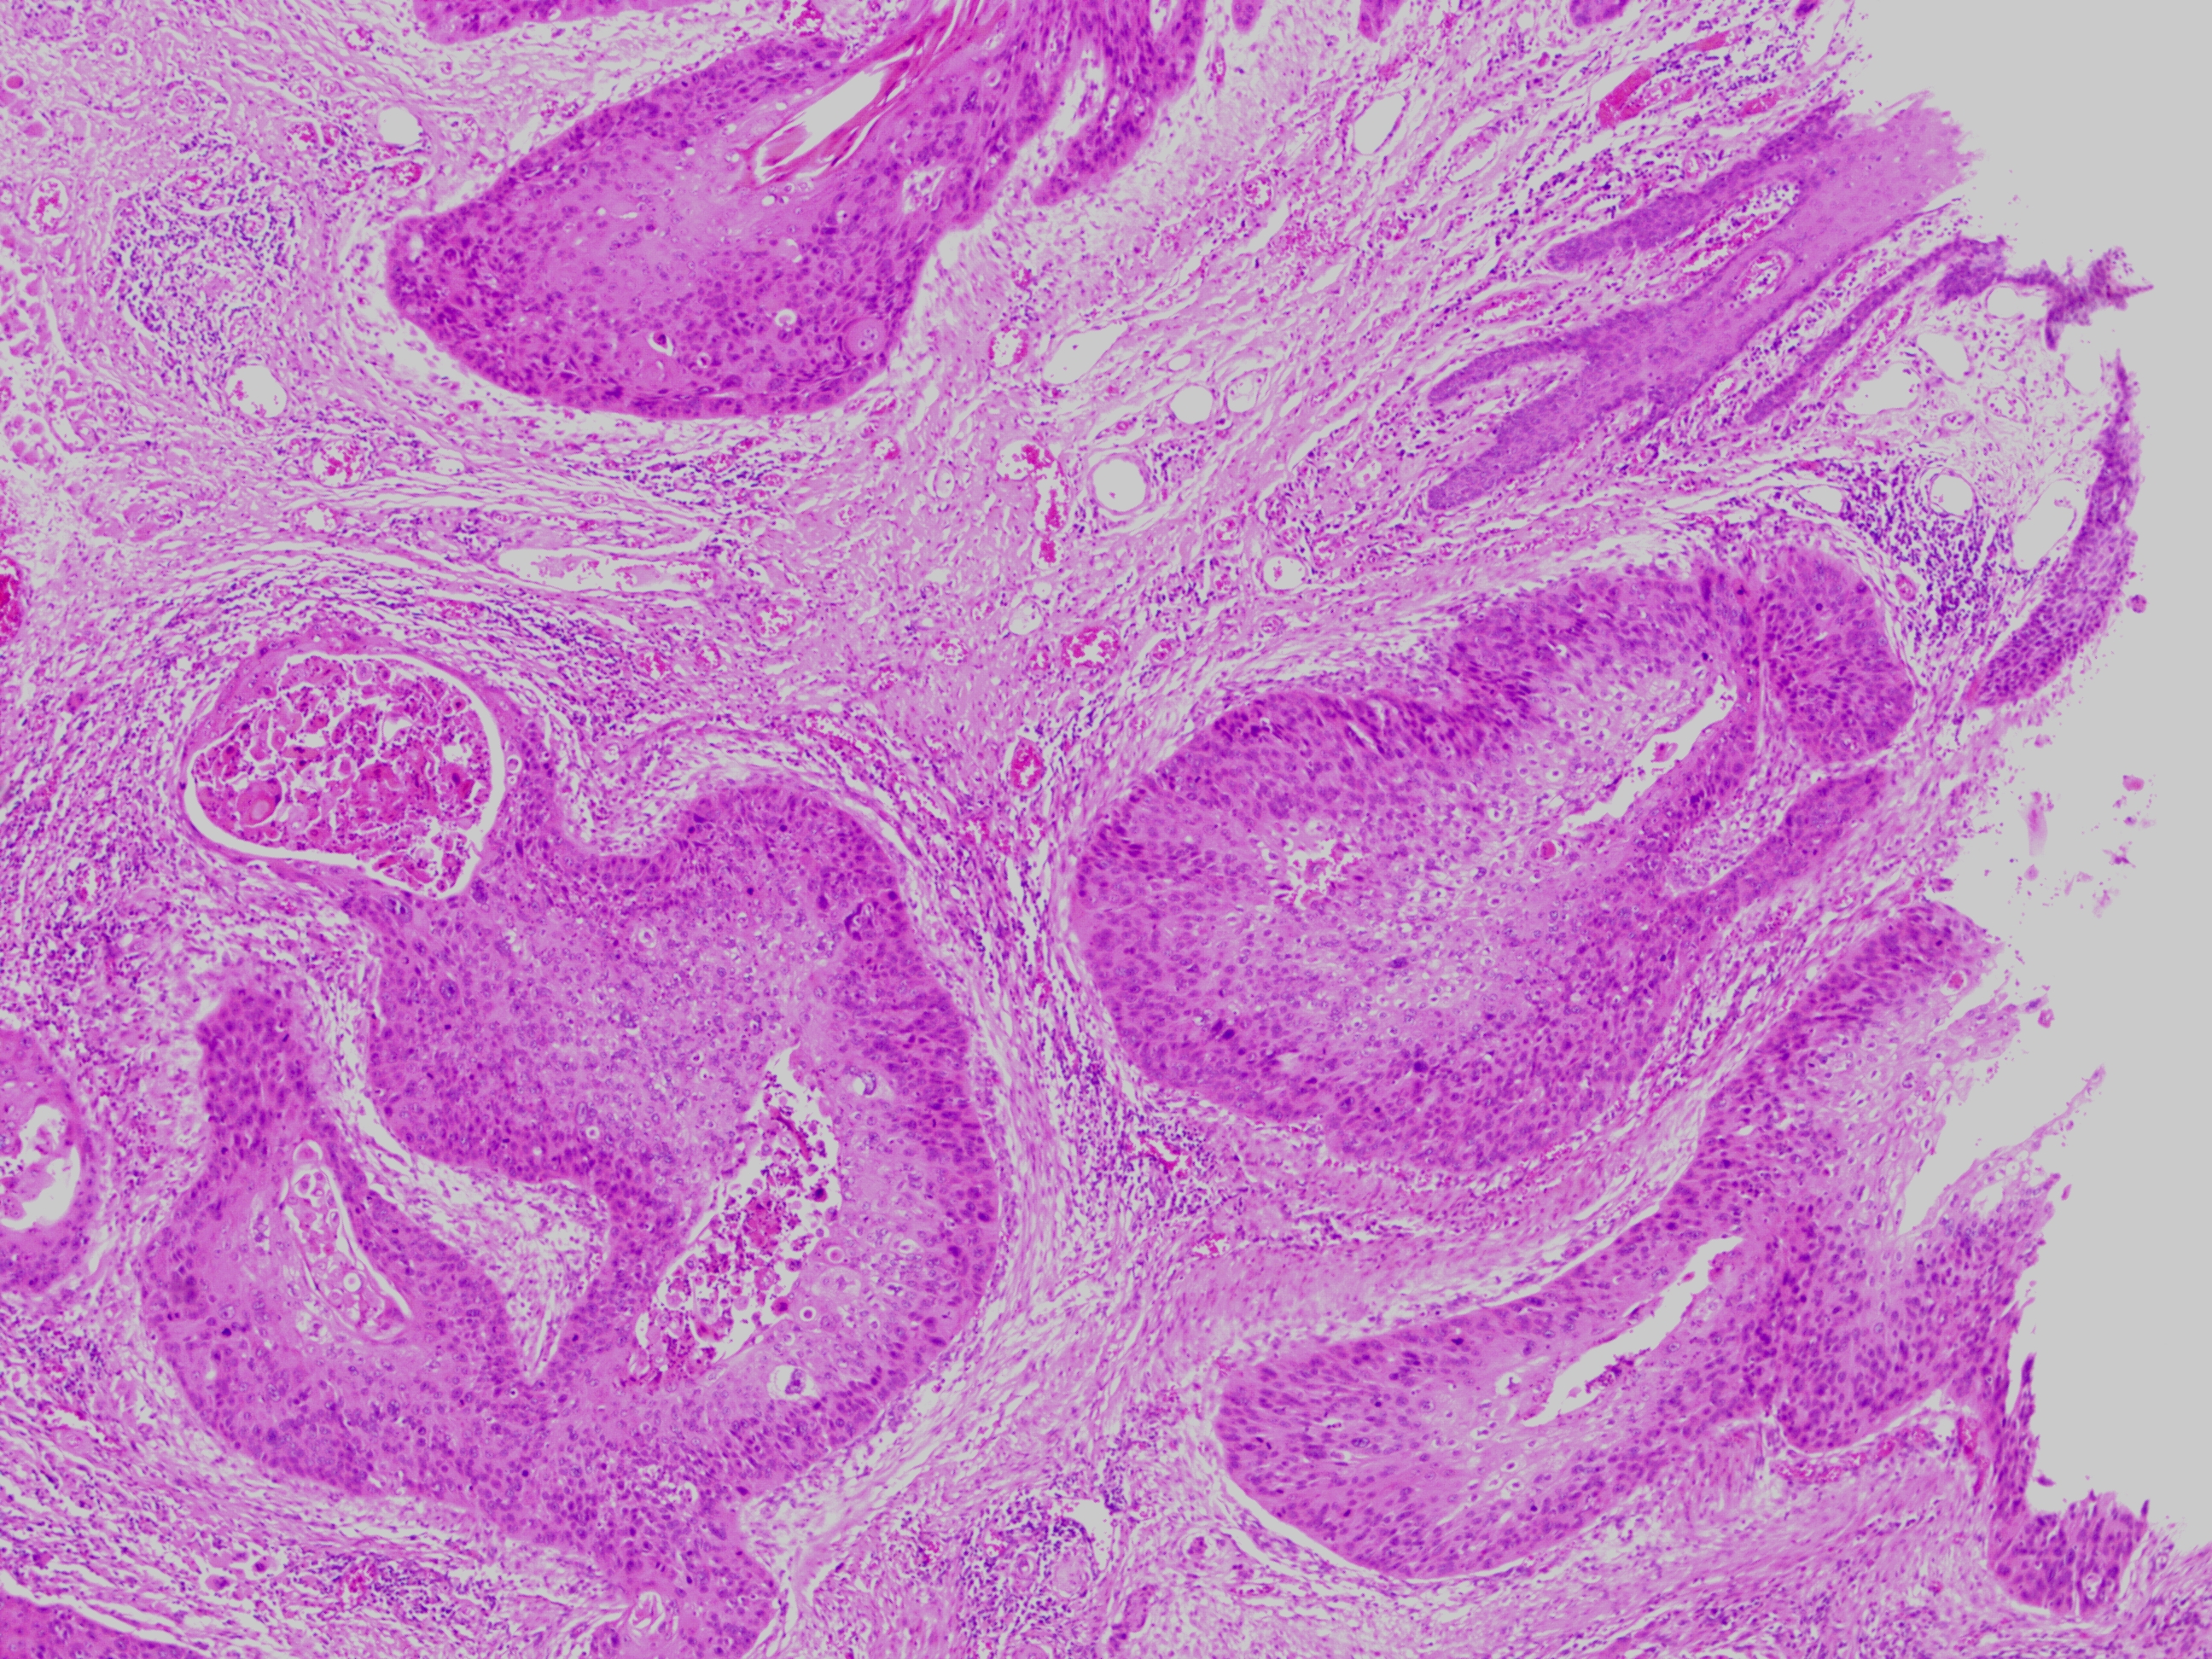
(H&E, total magnification 40×)
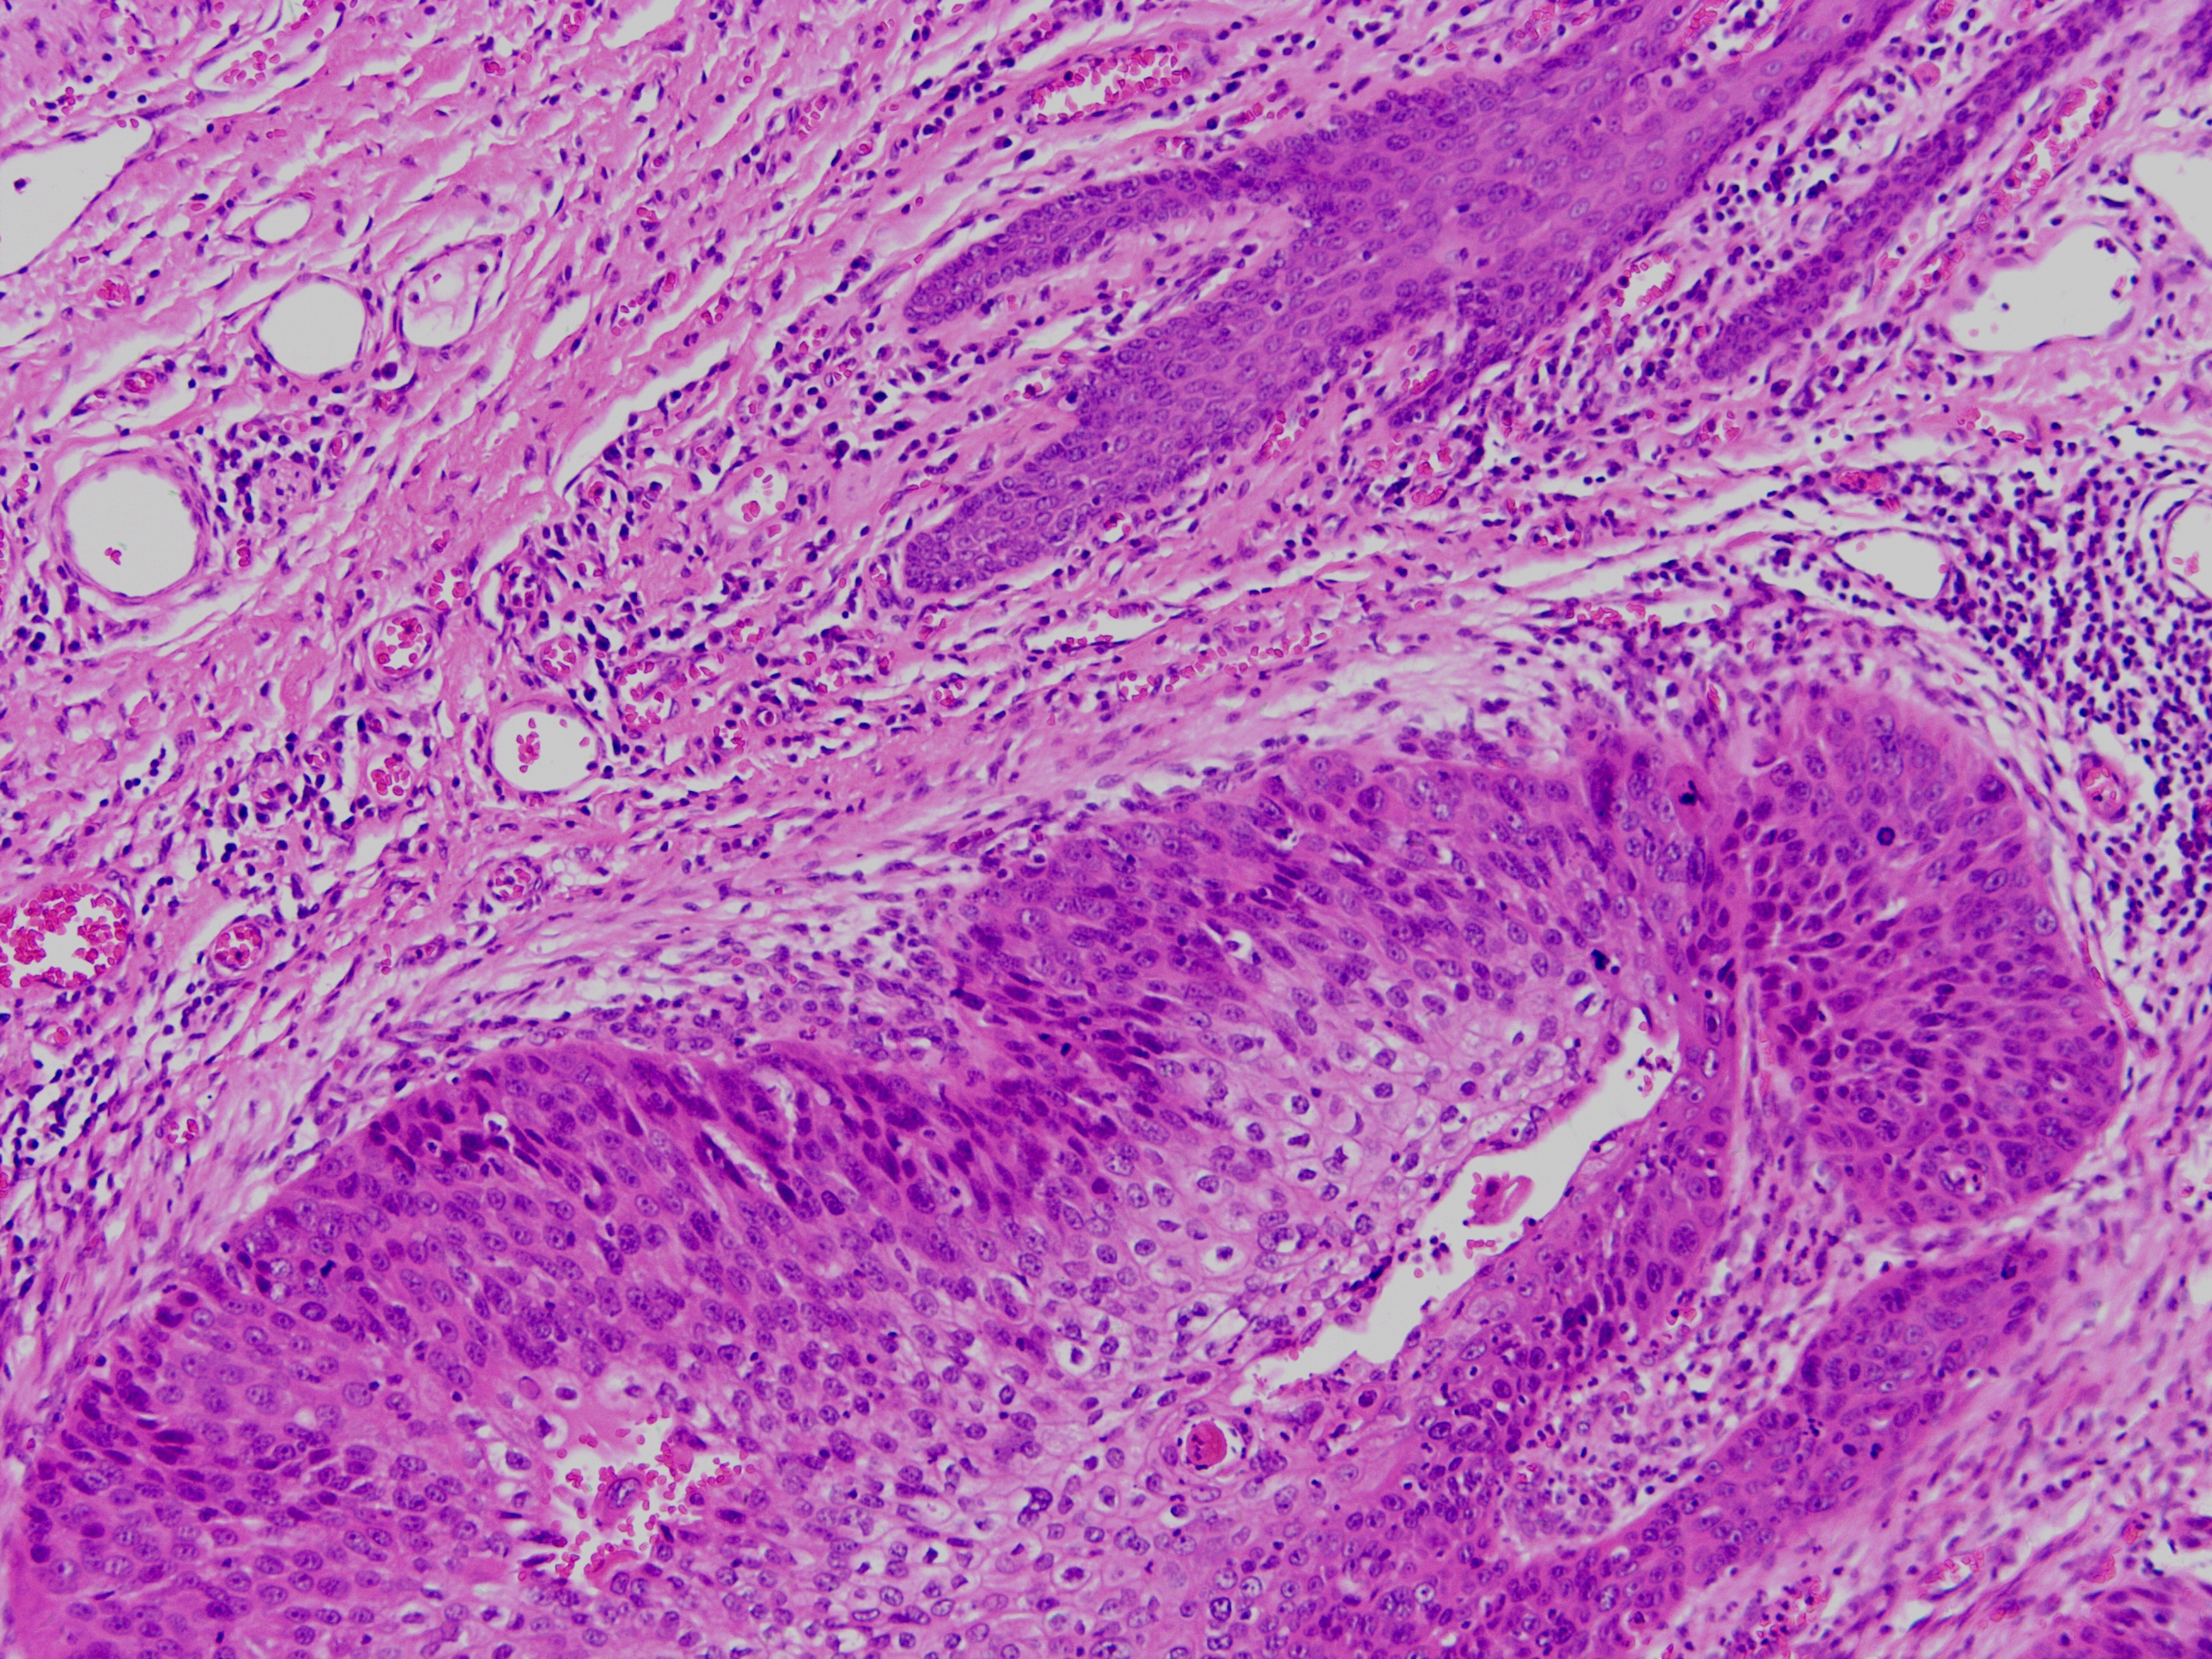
(H&E, total magnification 100×)
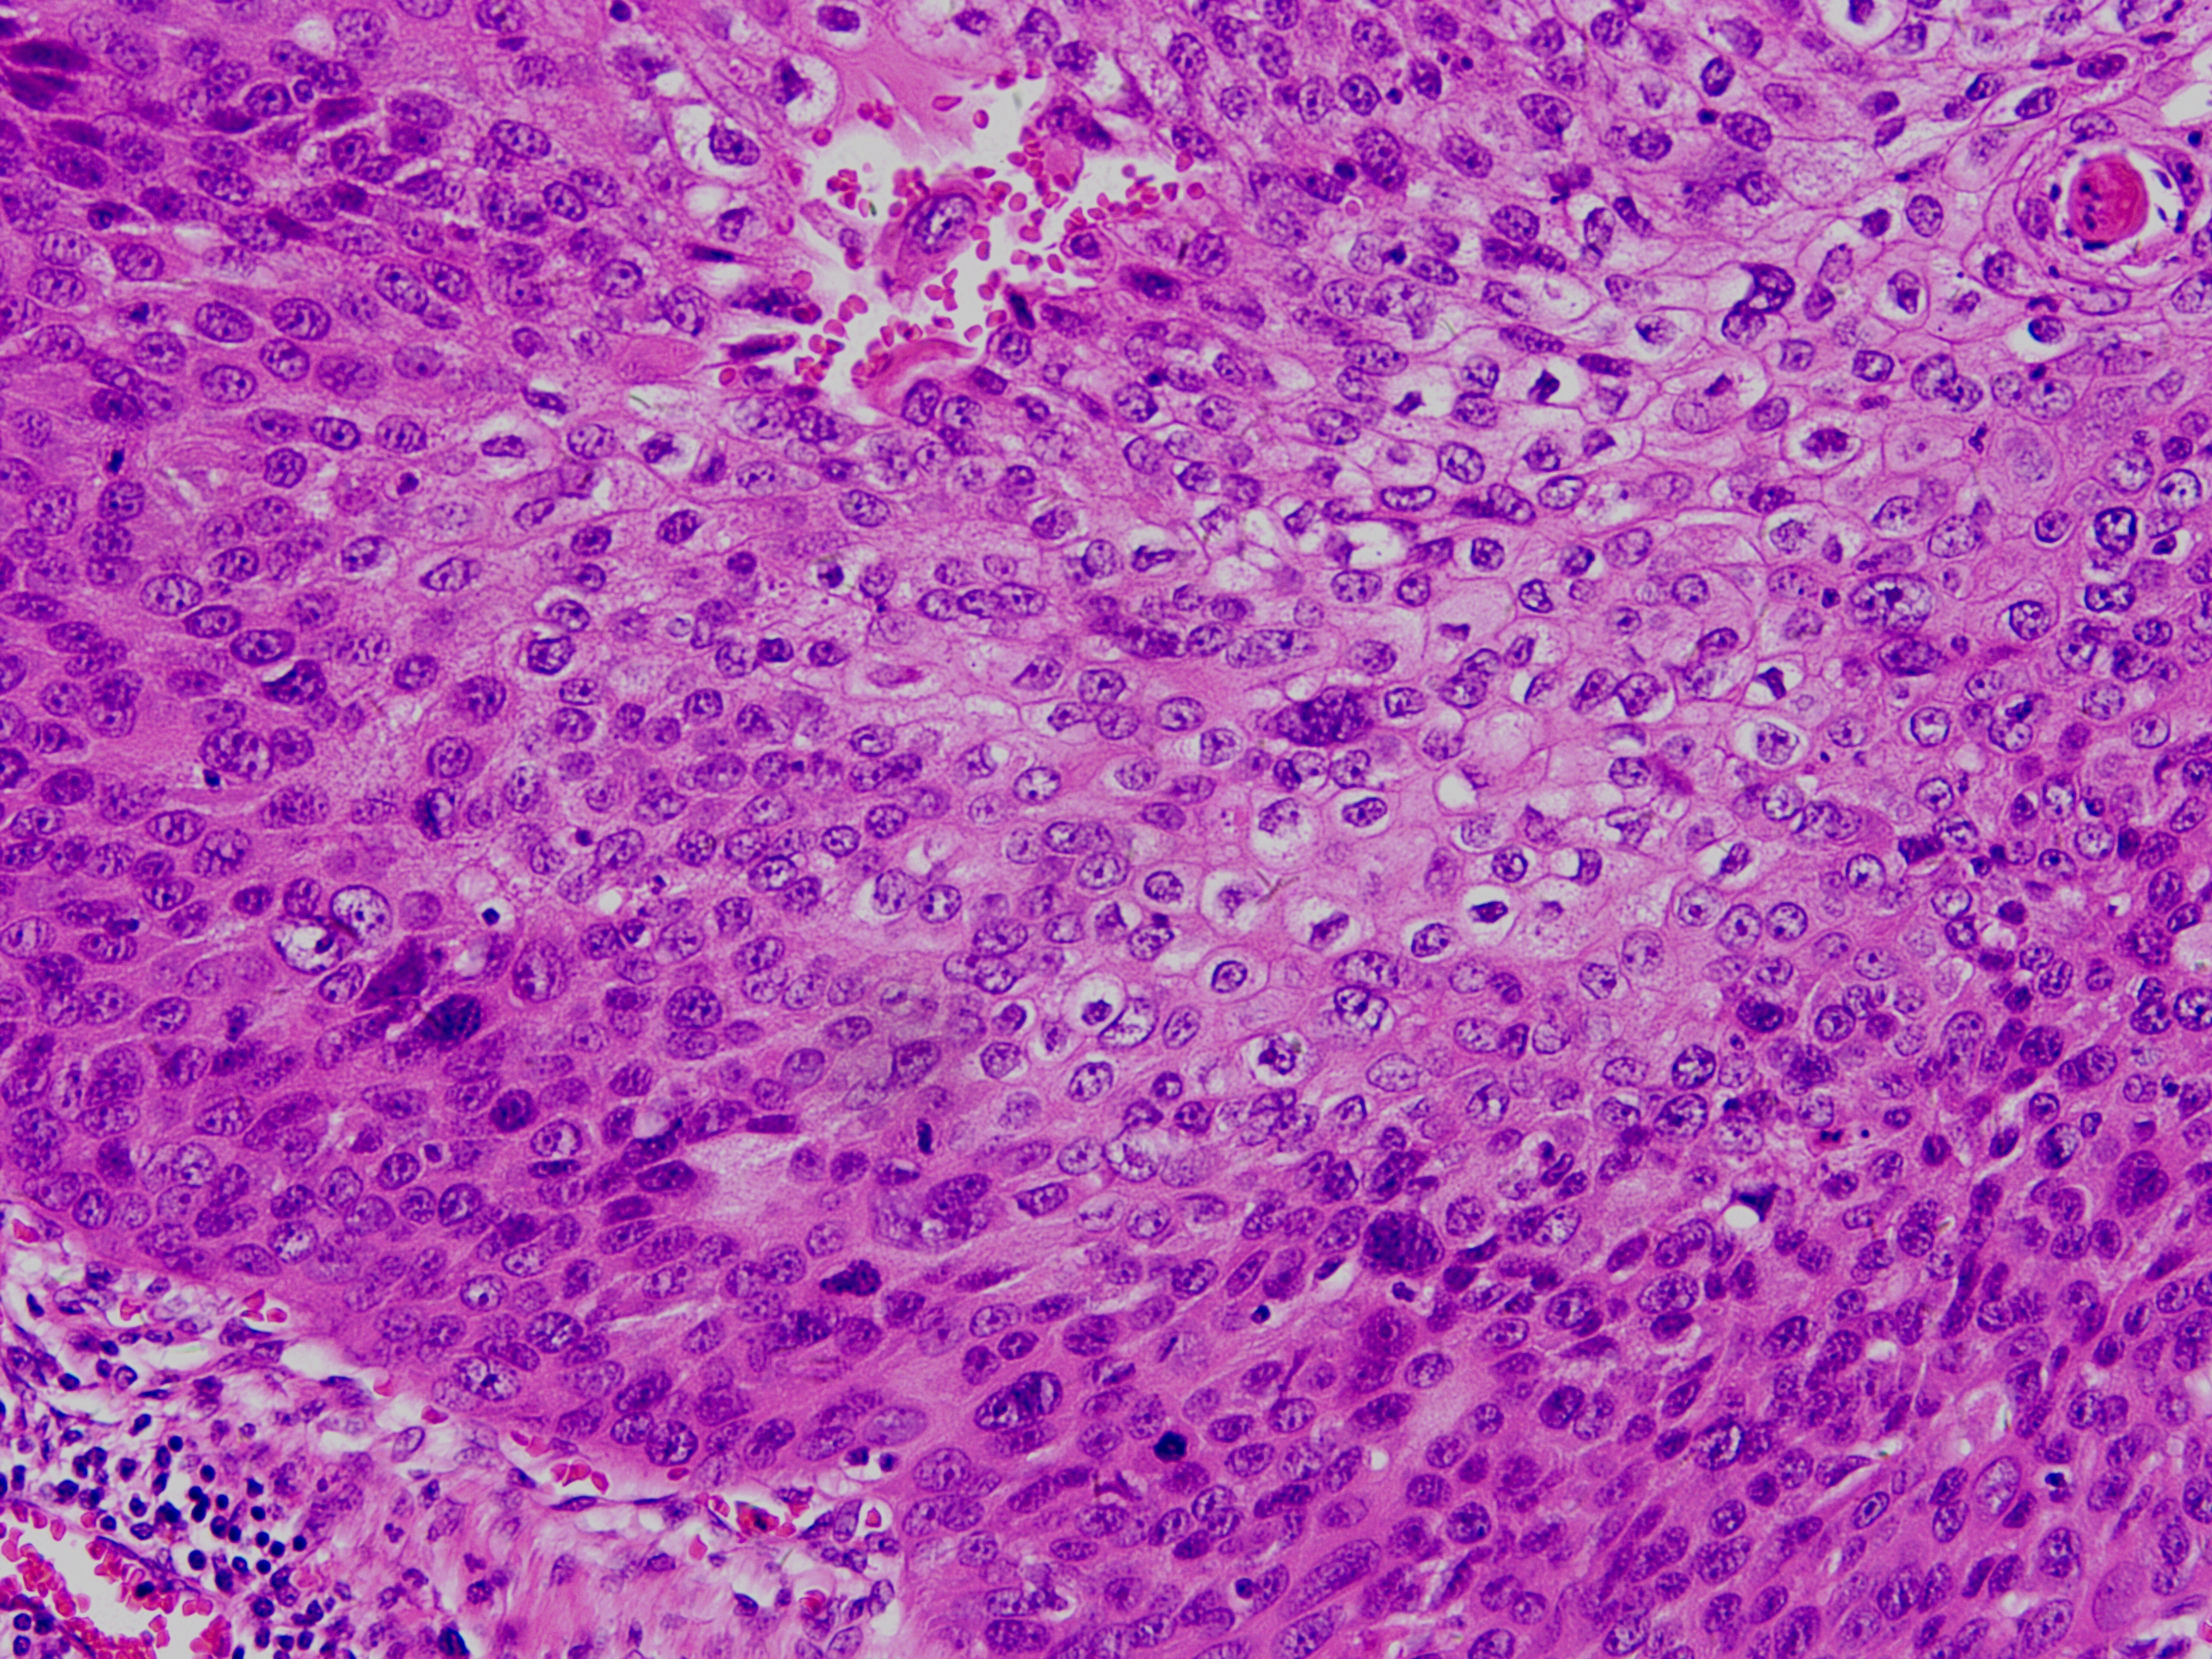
(H&E, total magnification 200×)
Formalin-fixed, paraffin-embedded tissue from the floor of the mouth, stained with H&E; three microscope photos from the tumor.
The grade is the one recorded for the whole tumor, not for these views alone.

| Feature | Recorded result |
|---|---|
| Diagnosis | squamous cell carcinoma |
| Tumor differentiation | moderately differentiated |